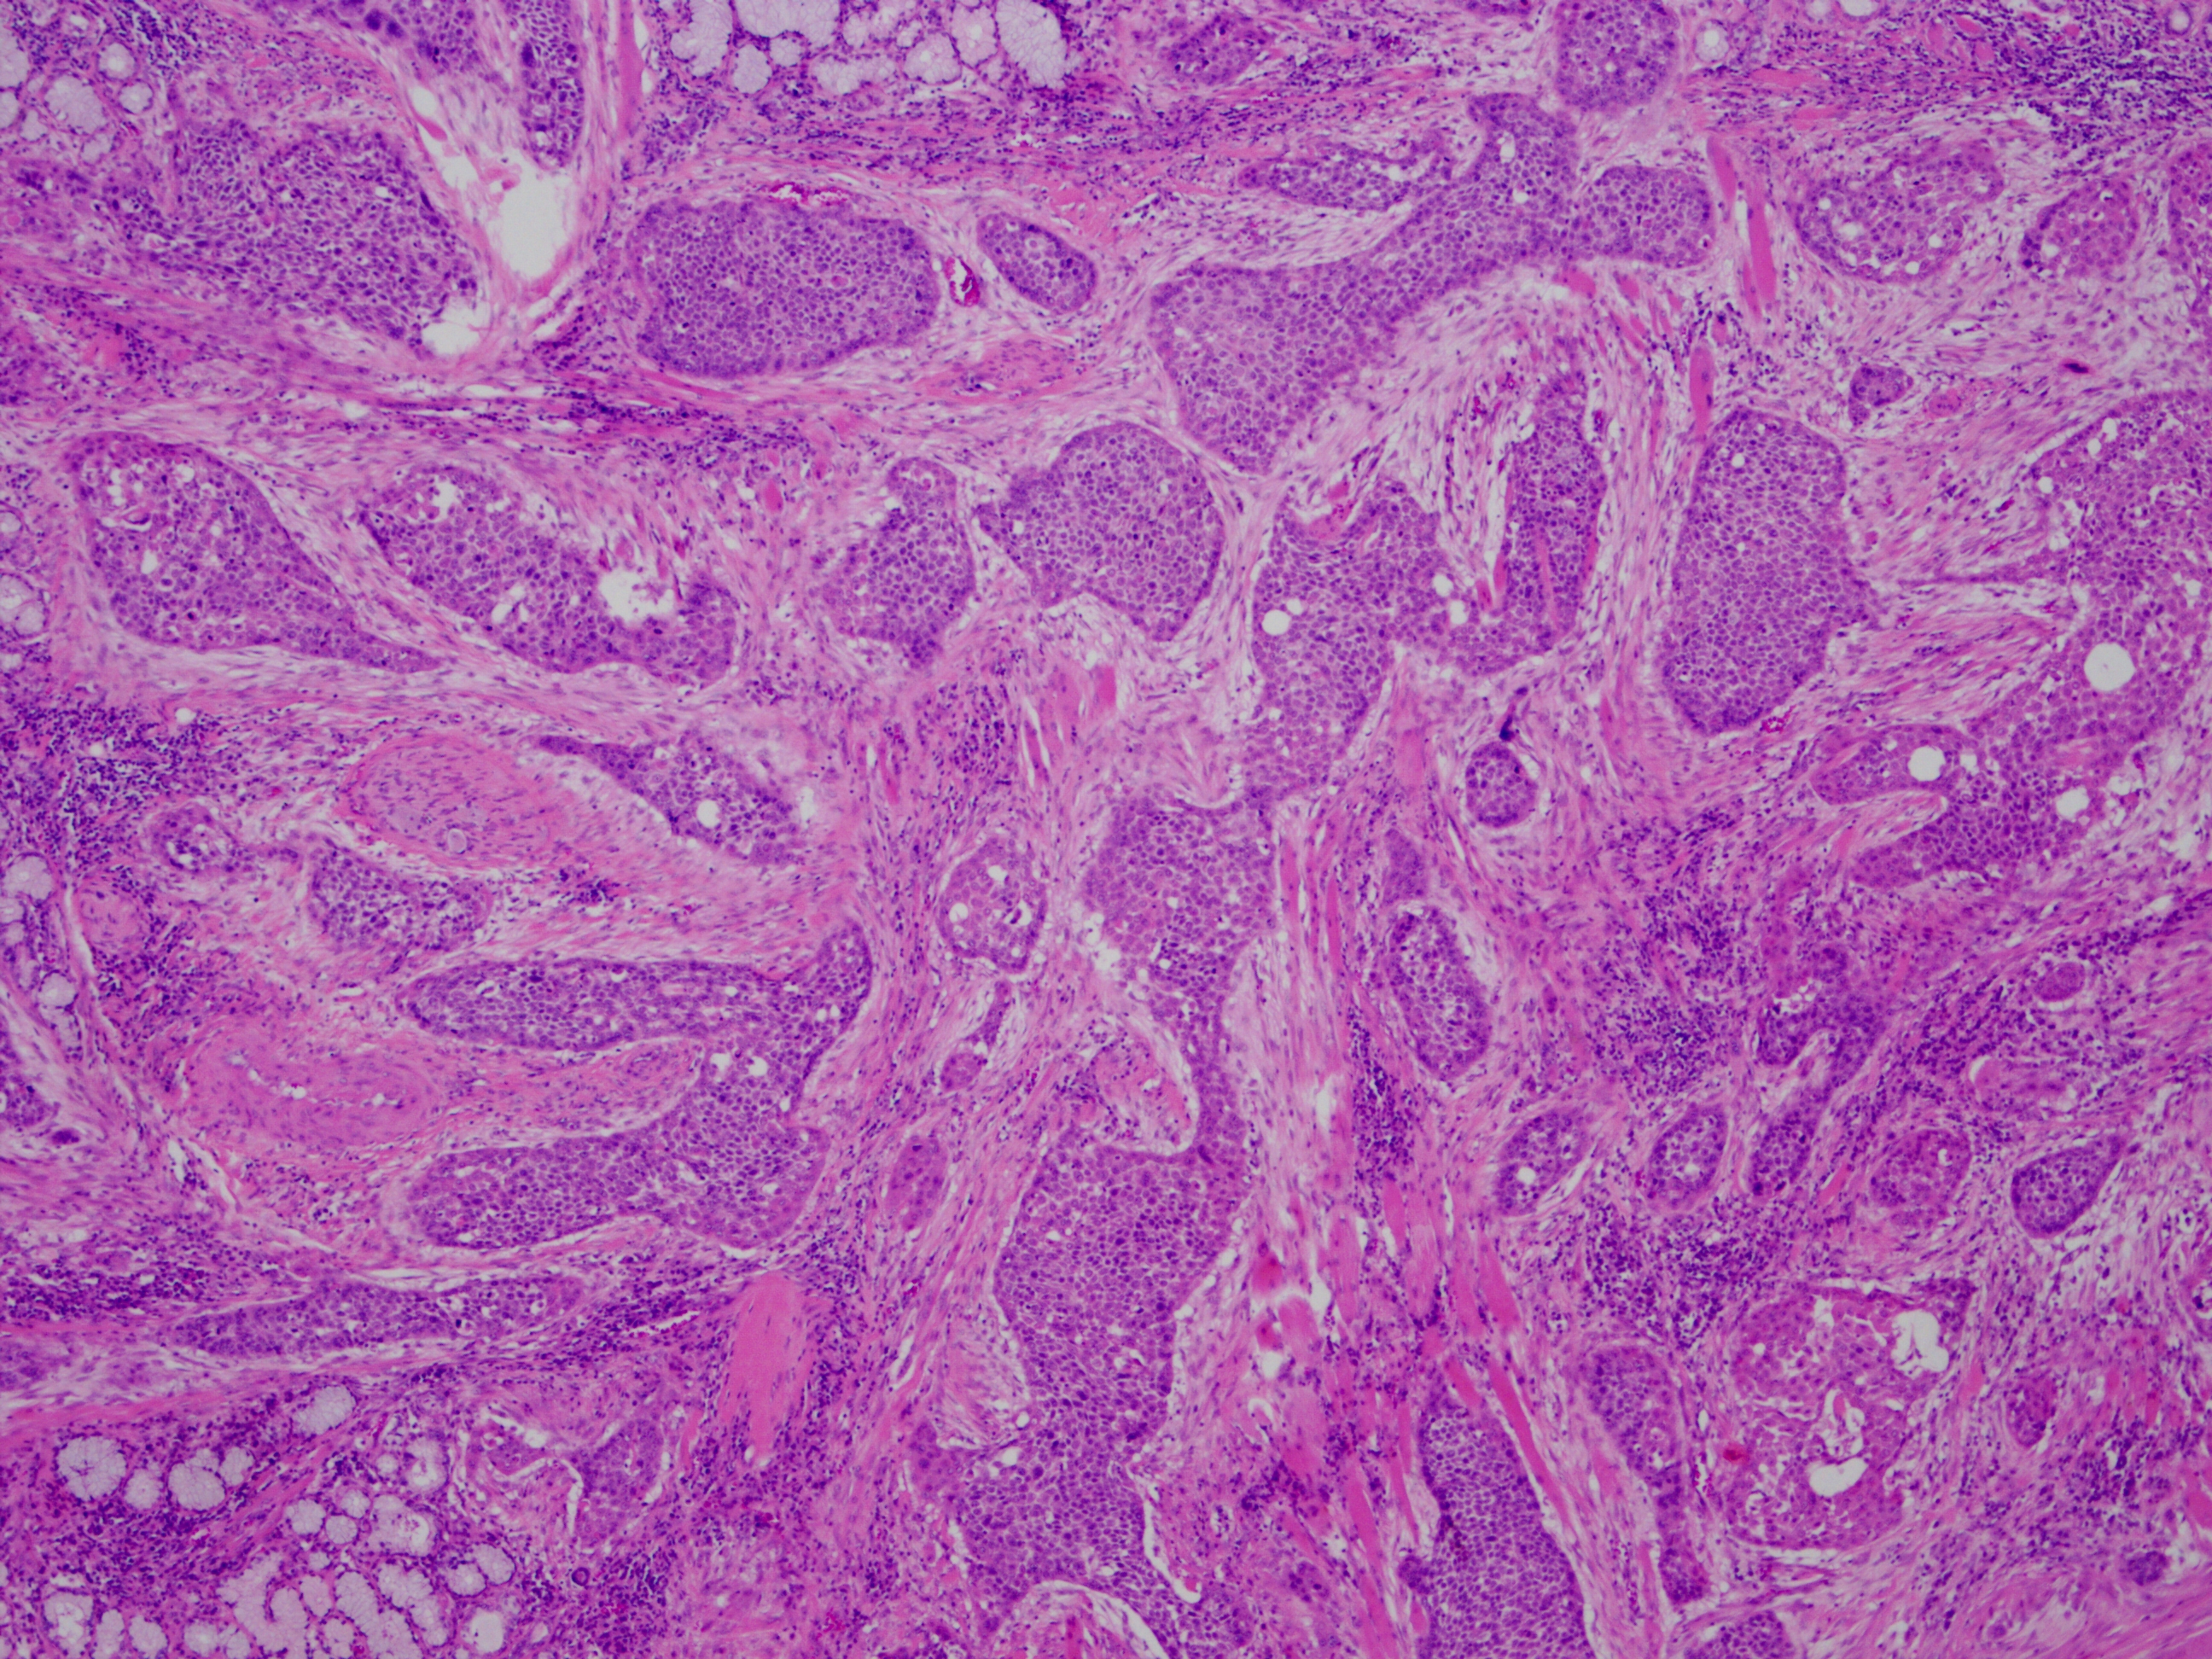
Above: 4x objective.
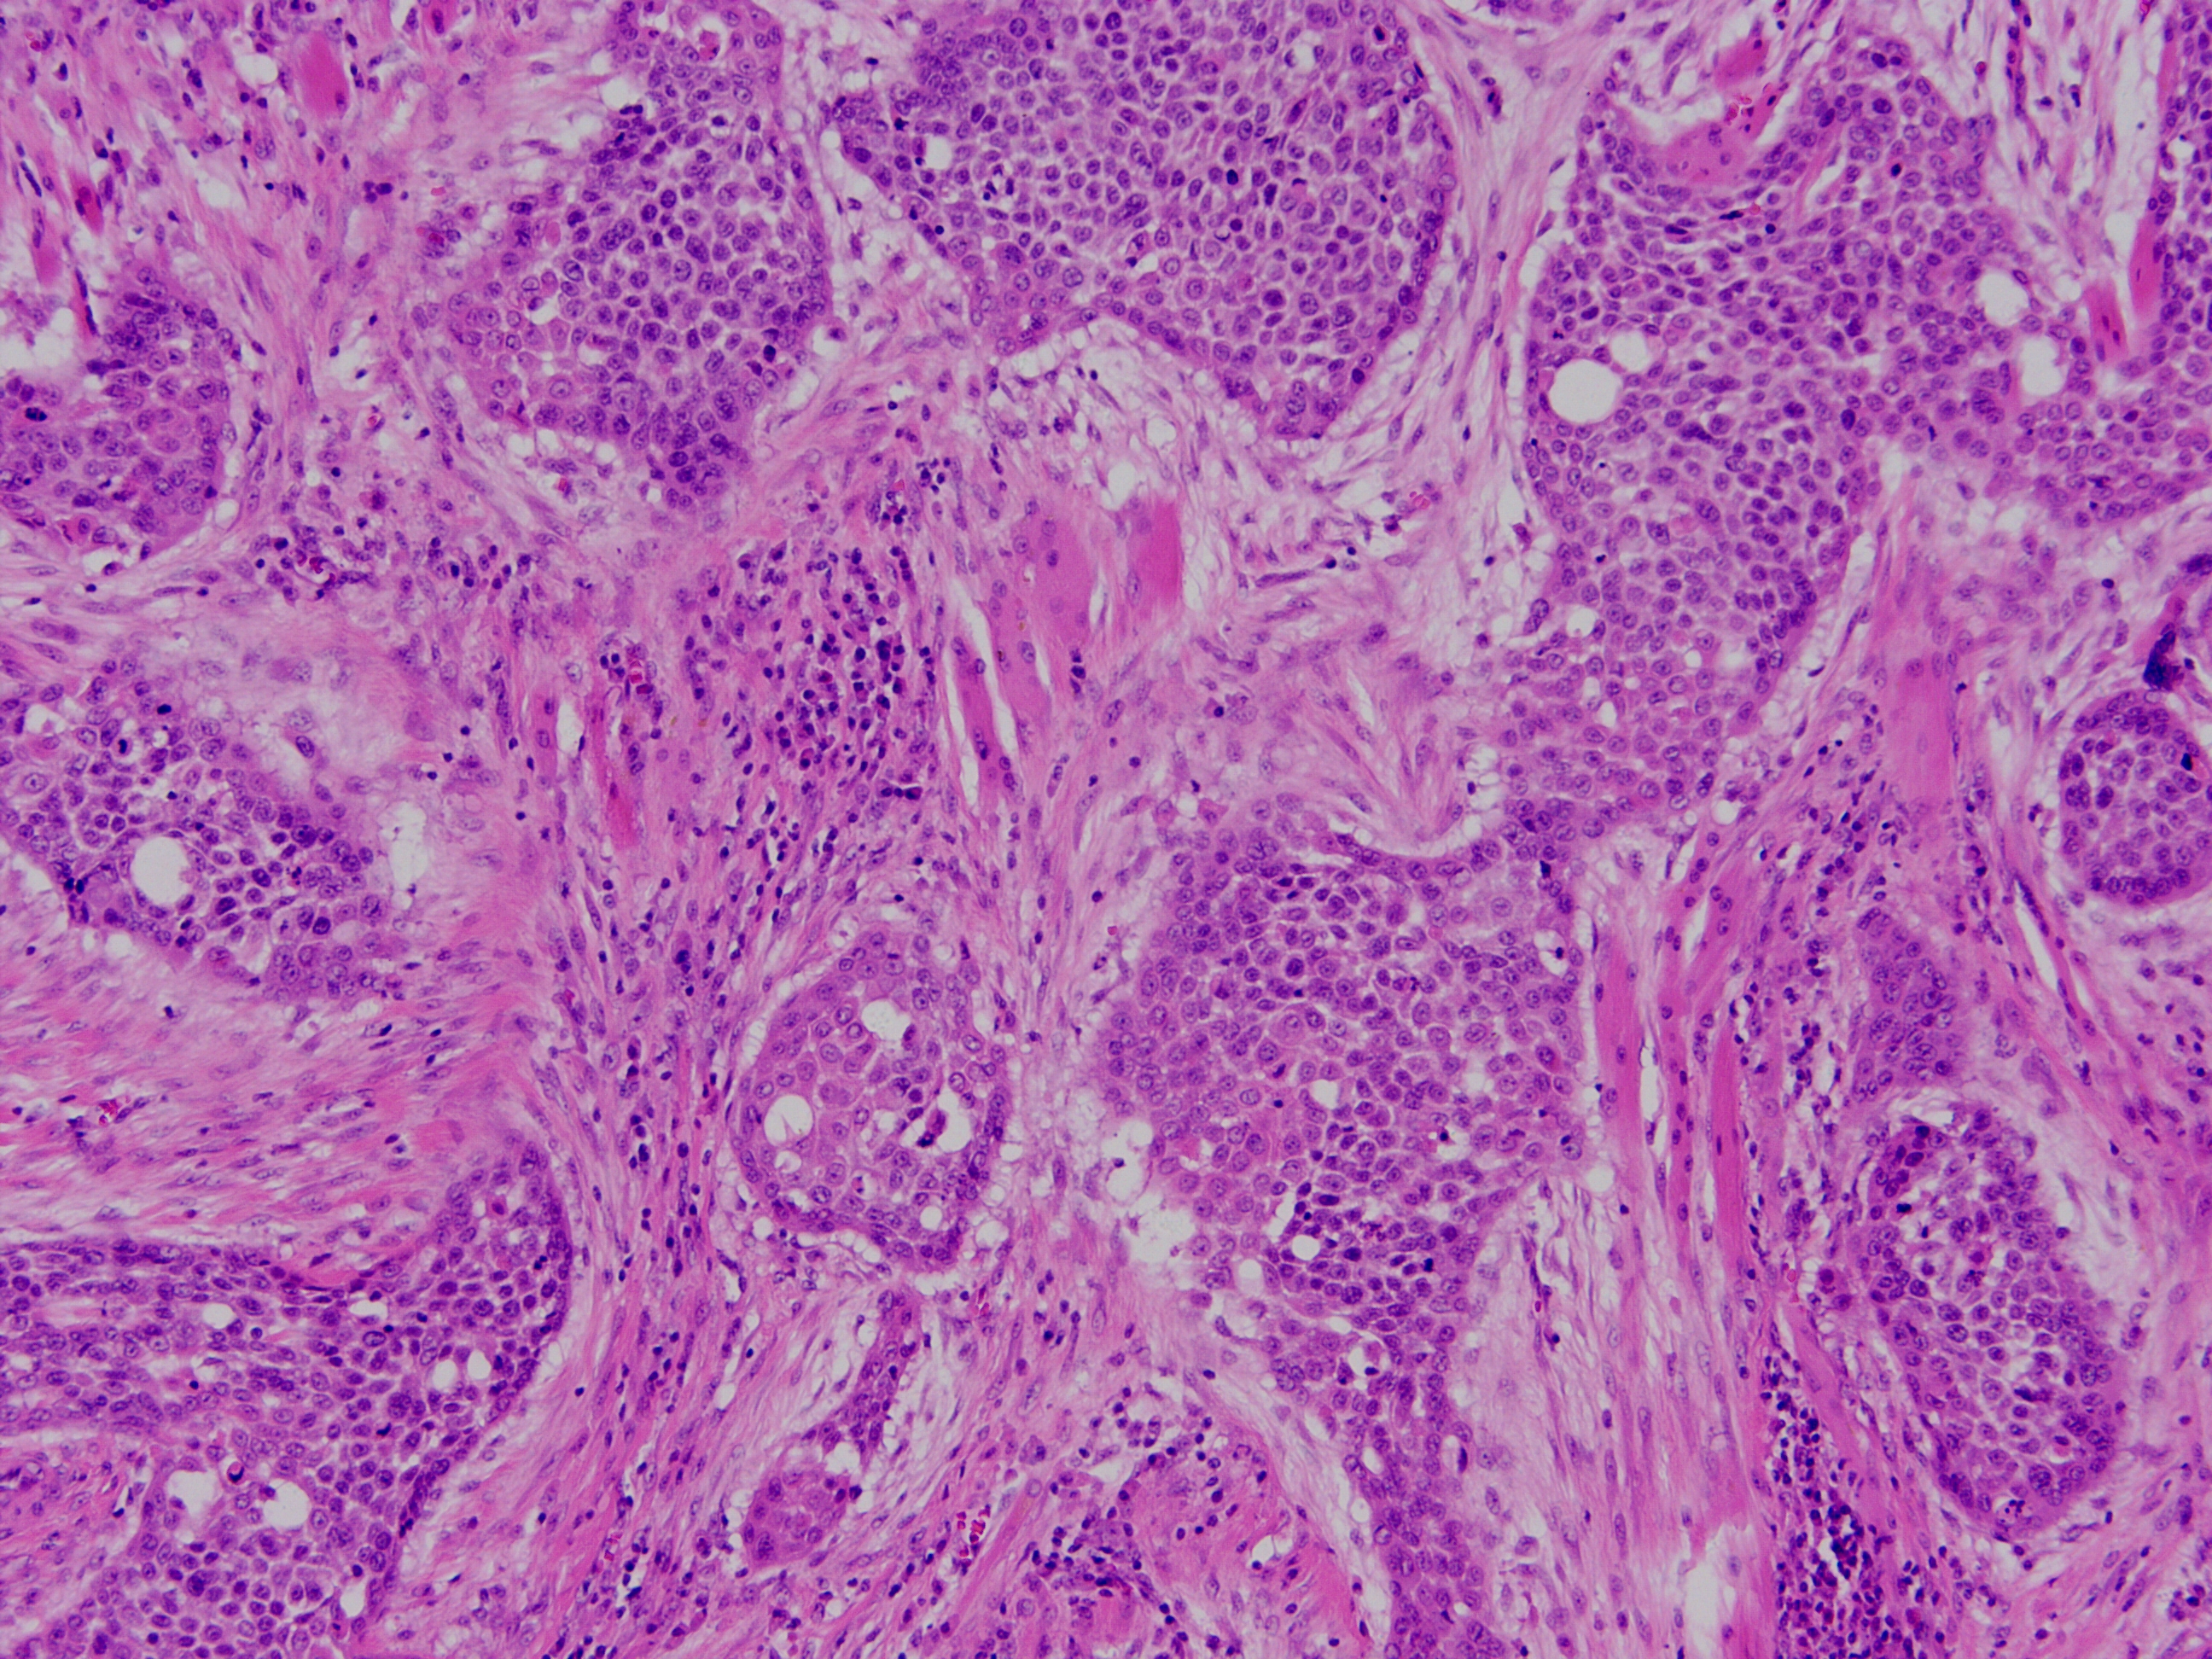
Above: 10x objective.
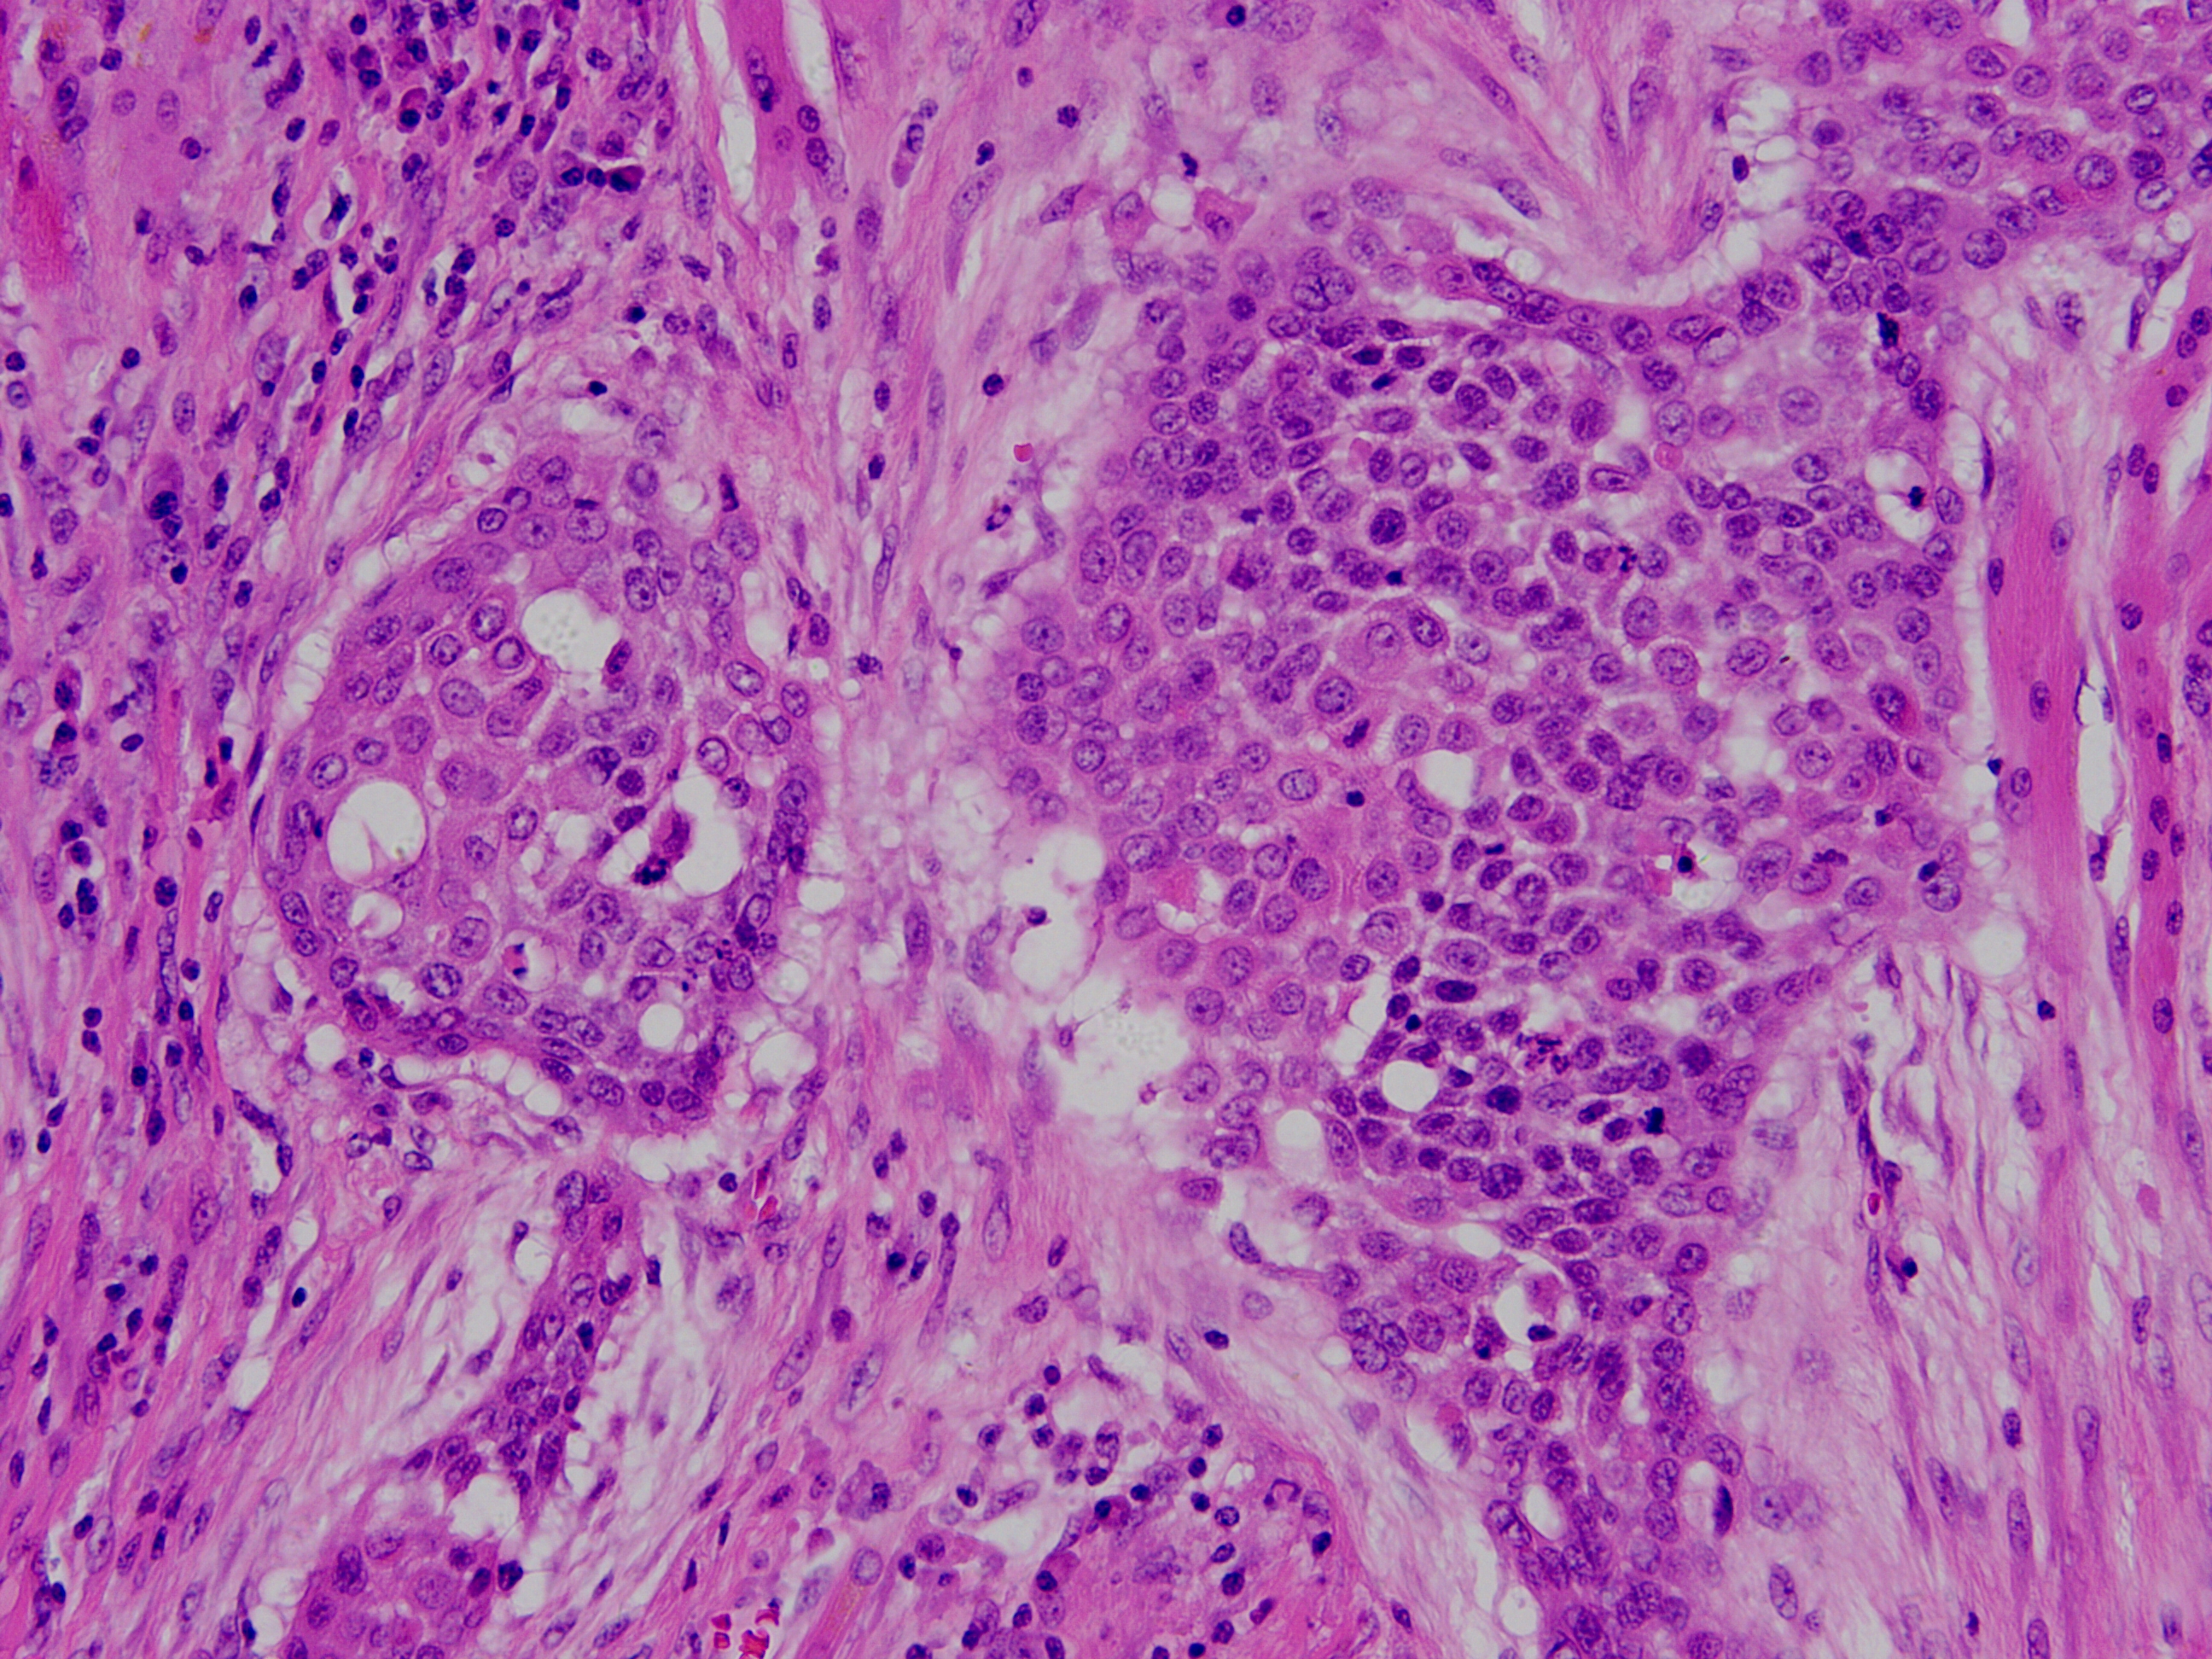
Above: 20x objective.
Histology of a lesion of the tongue (H&E). The pathologist photographed the tumor core.
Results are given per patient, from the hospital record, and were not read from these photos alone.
Diagnosis: squamous cell carcinoma
Differentiation: poorly differentiated
Intravascular tumor emboli: present
Perineural invasion (PNI): present
Regional lymph node metastasis: present
Surgical margin: clear of tumor